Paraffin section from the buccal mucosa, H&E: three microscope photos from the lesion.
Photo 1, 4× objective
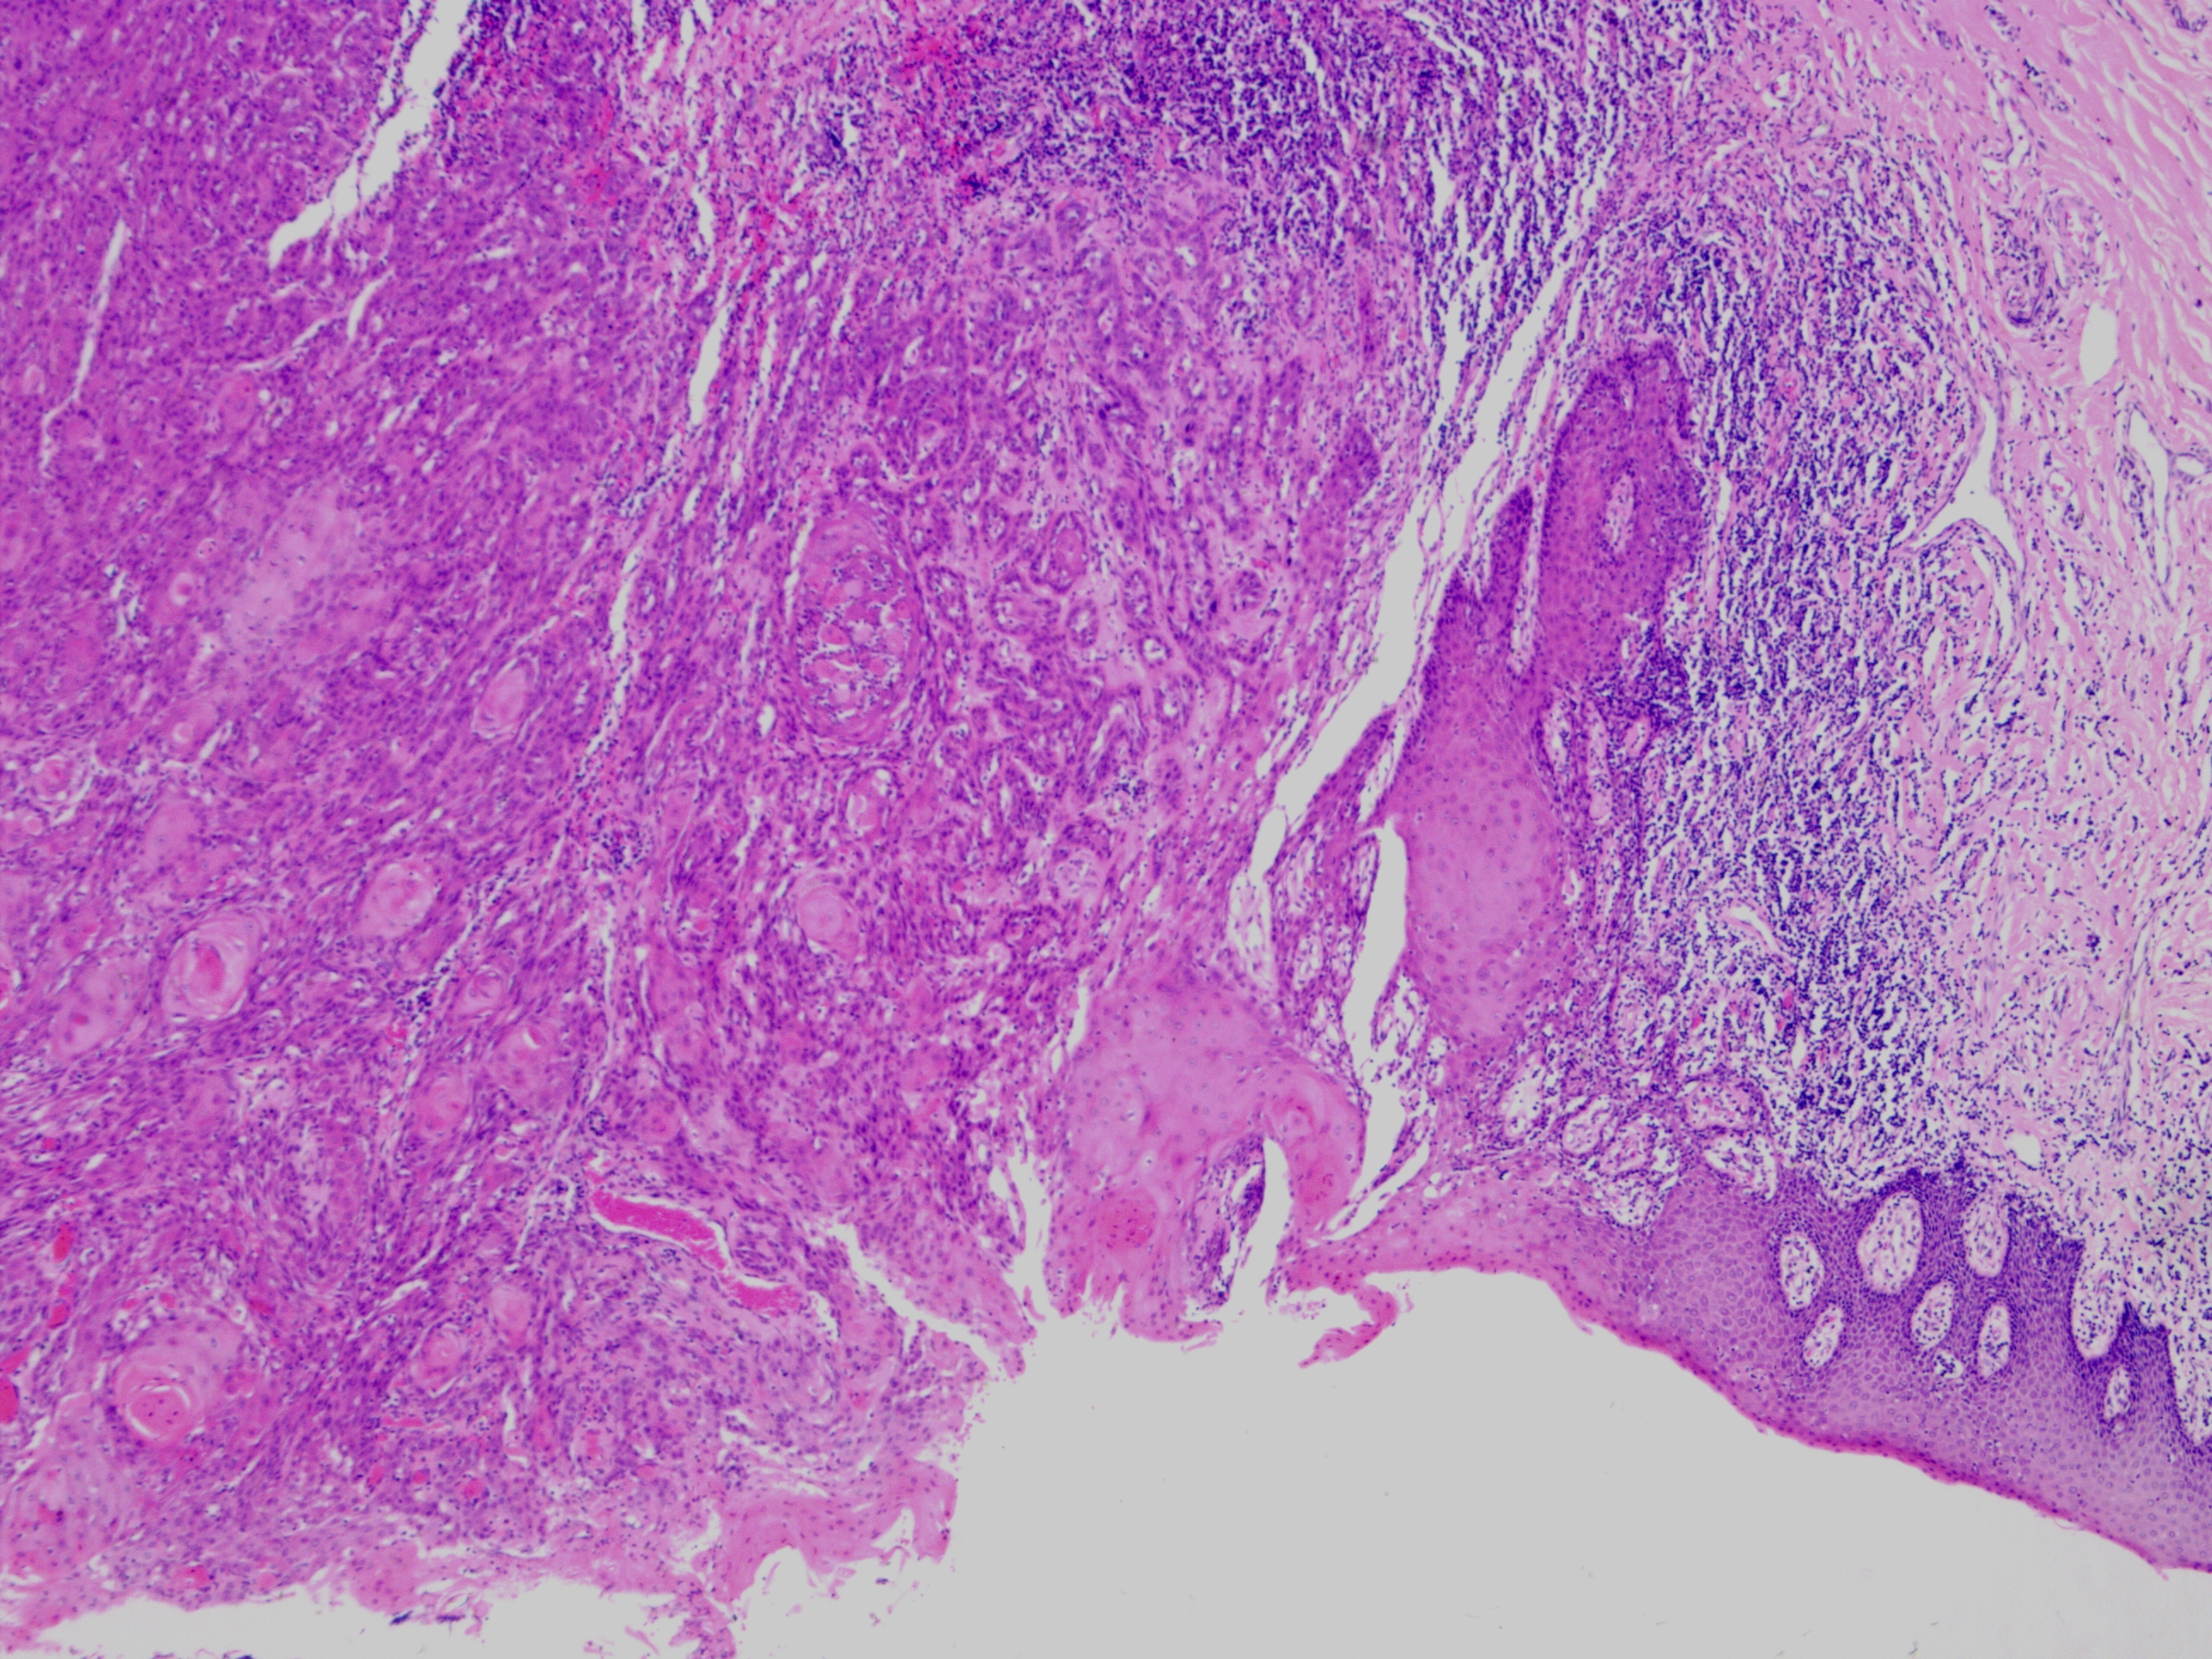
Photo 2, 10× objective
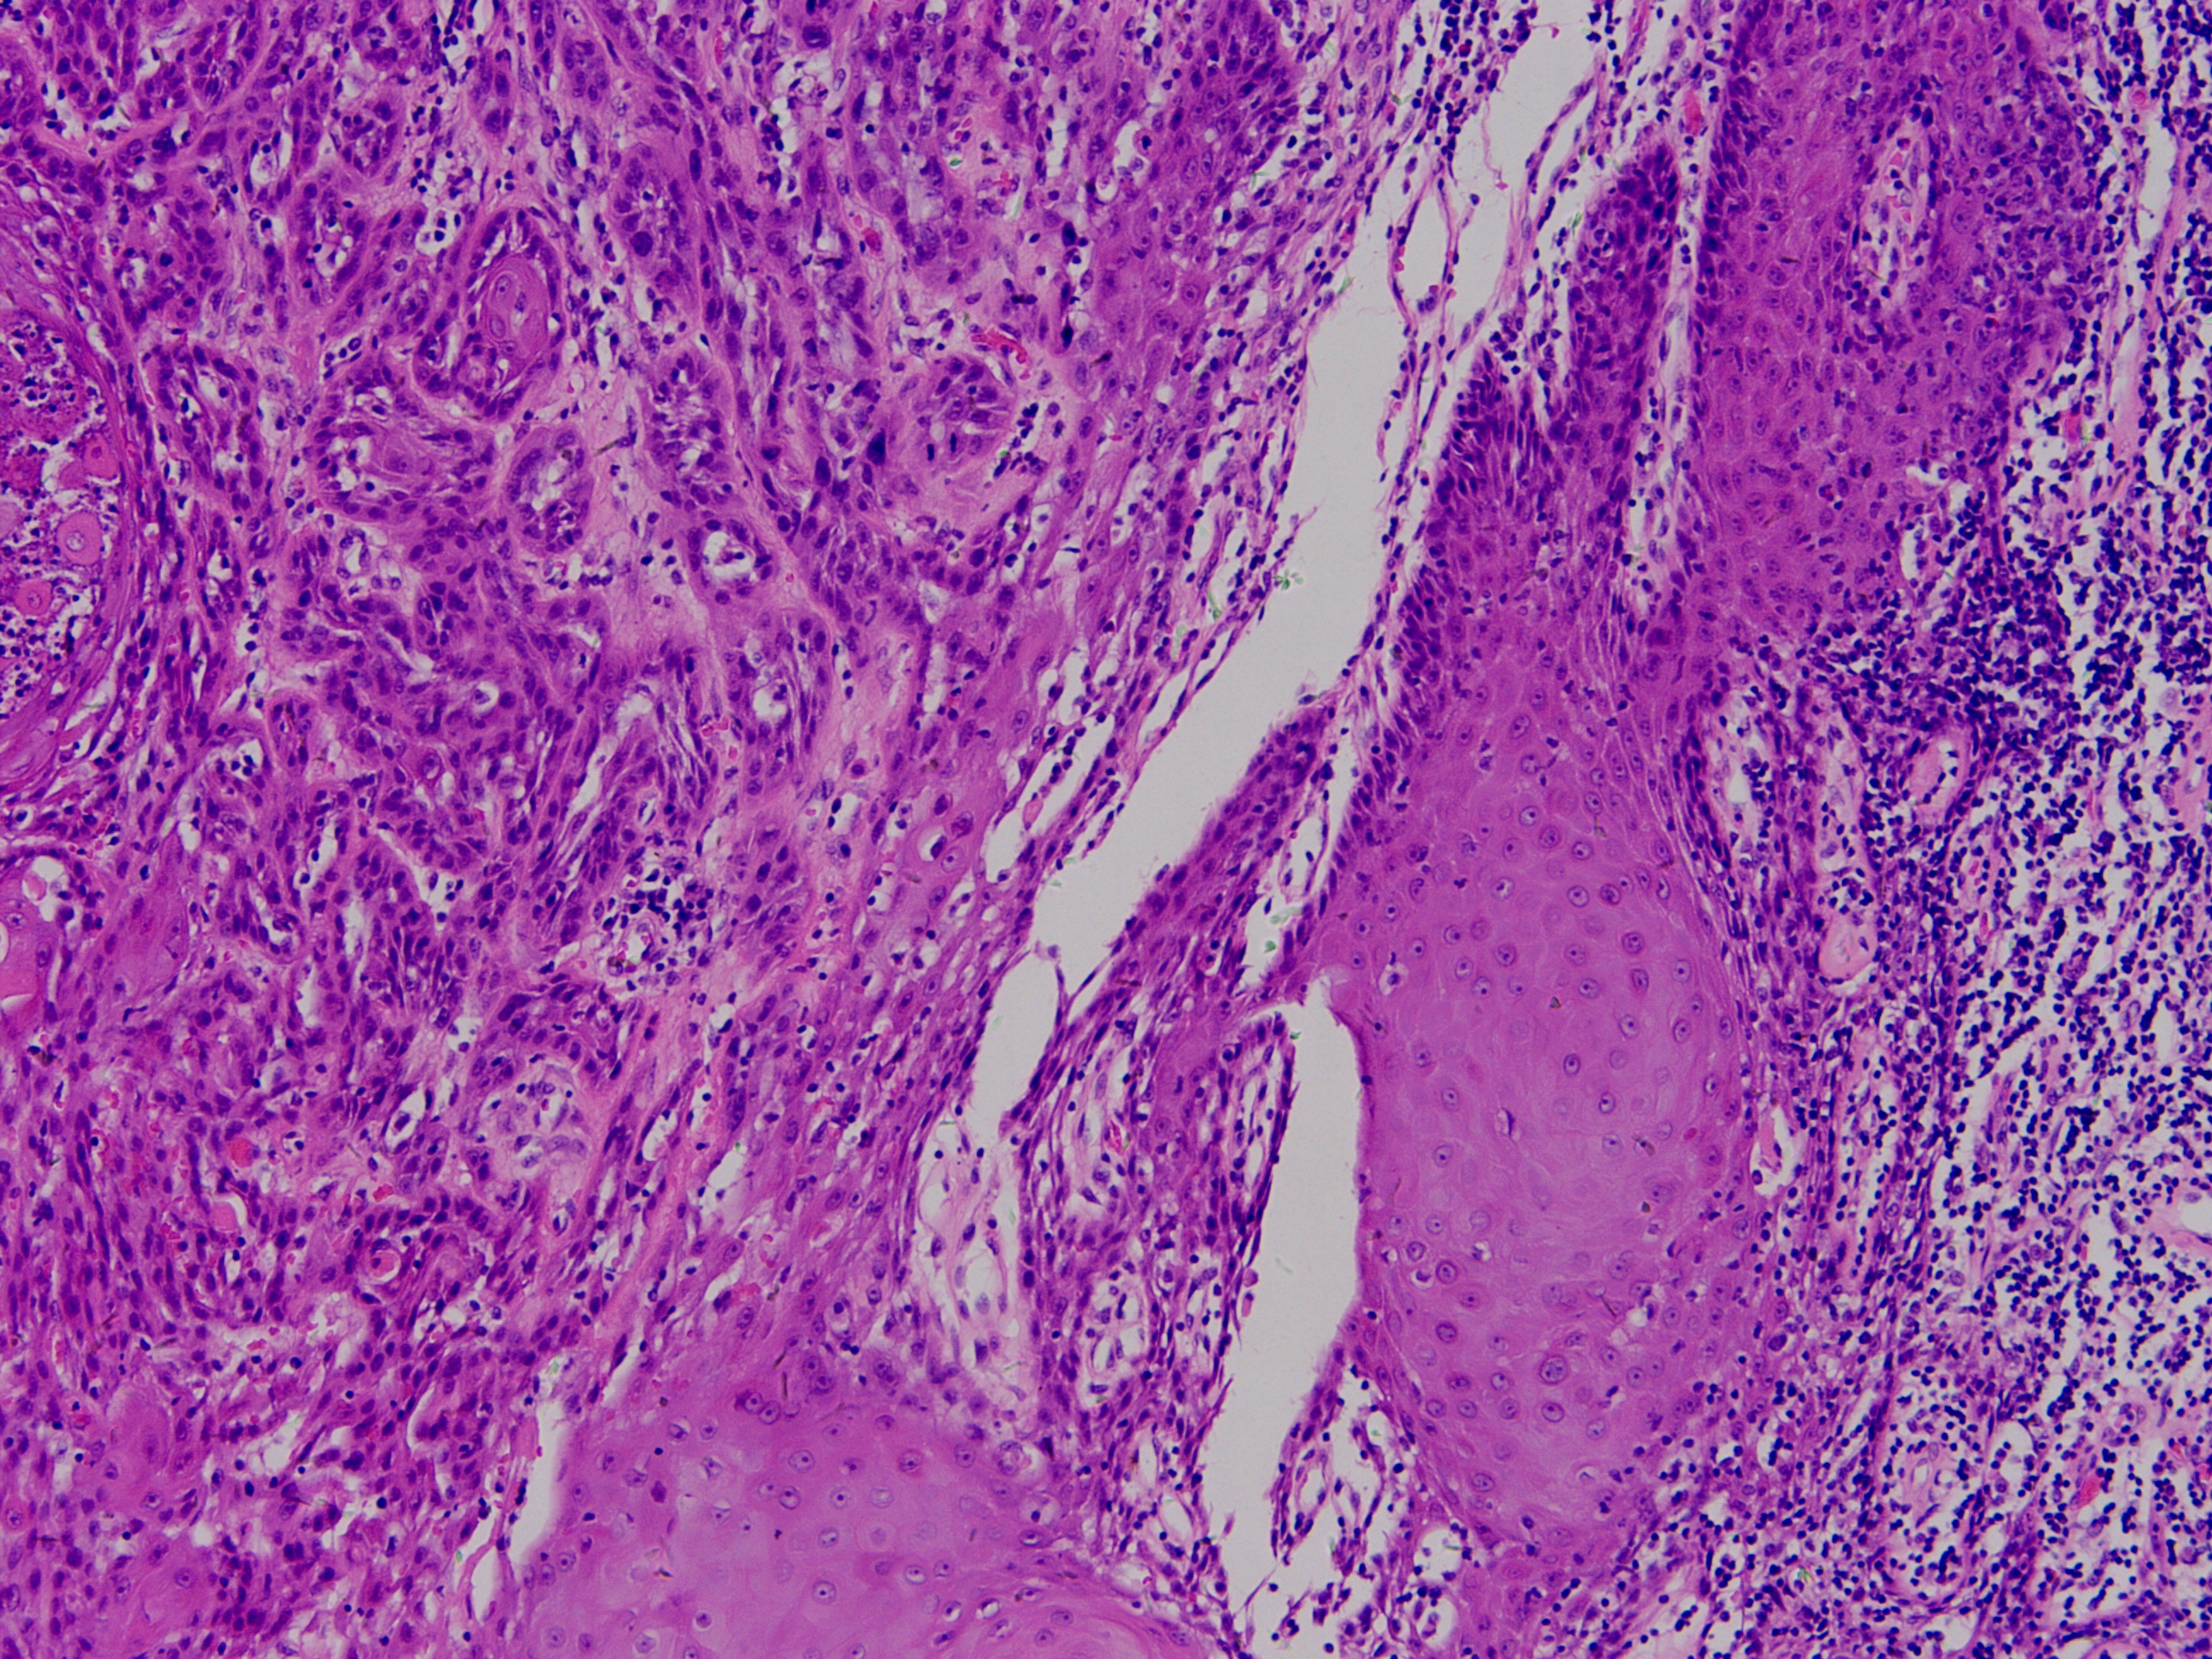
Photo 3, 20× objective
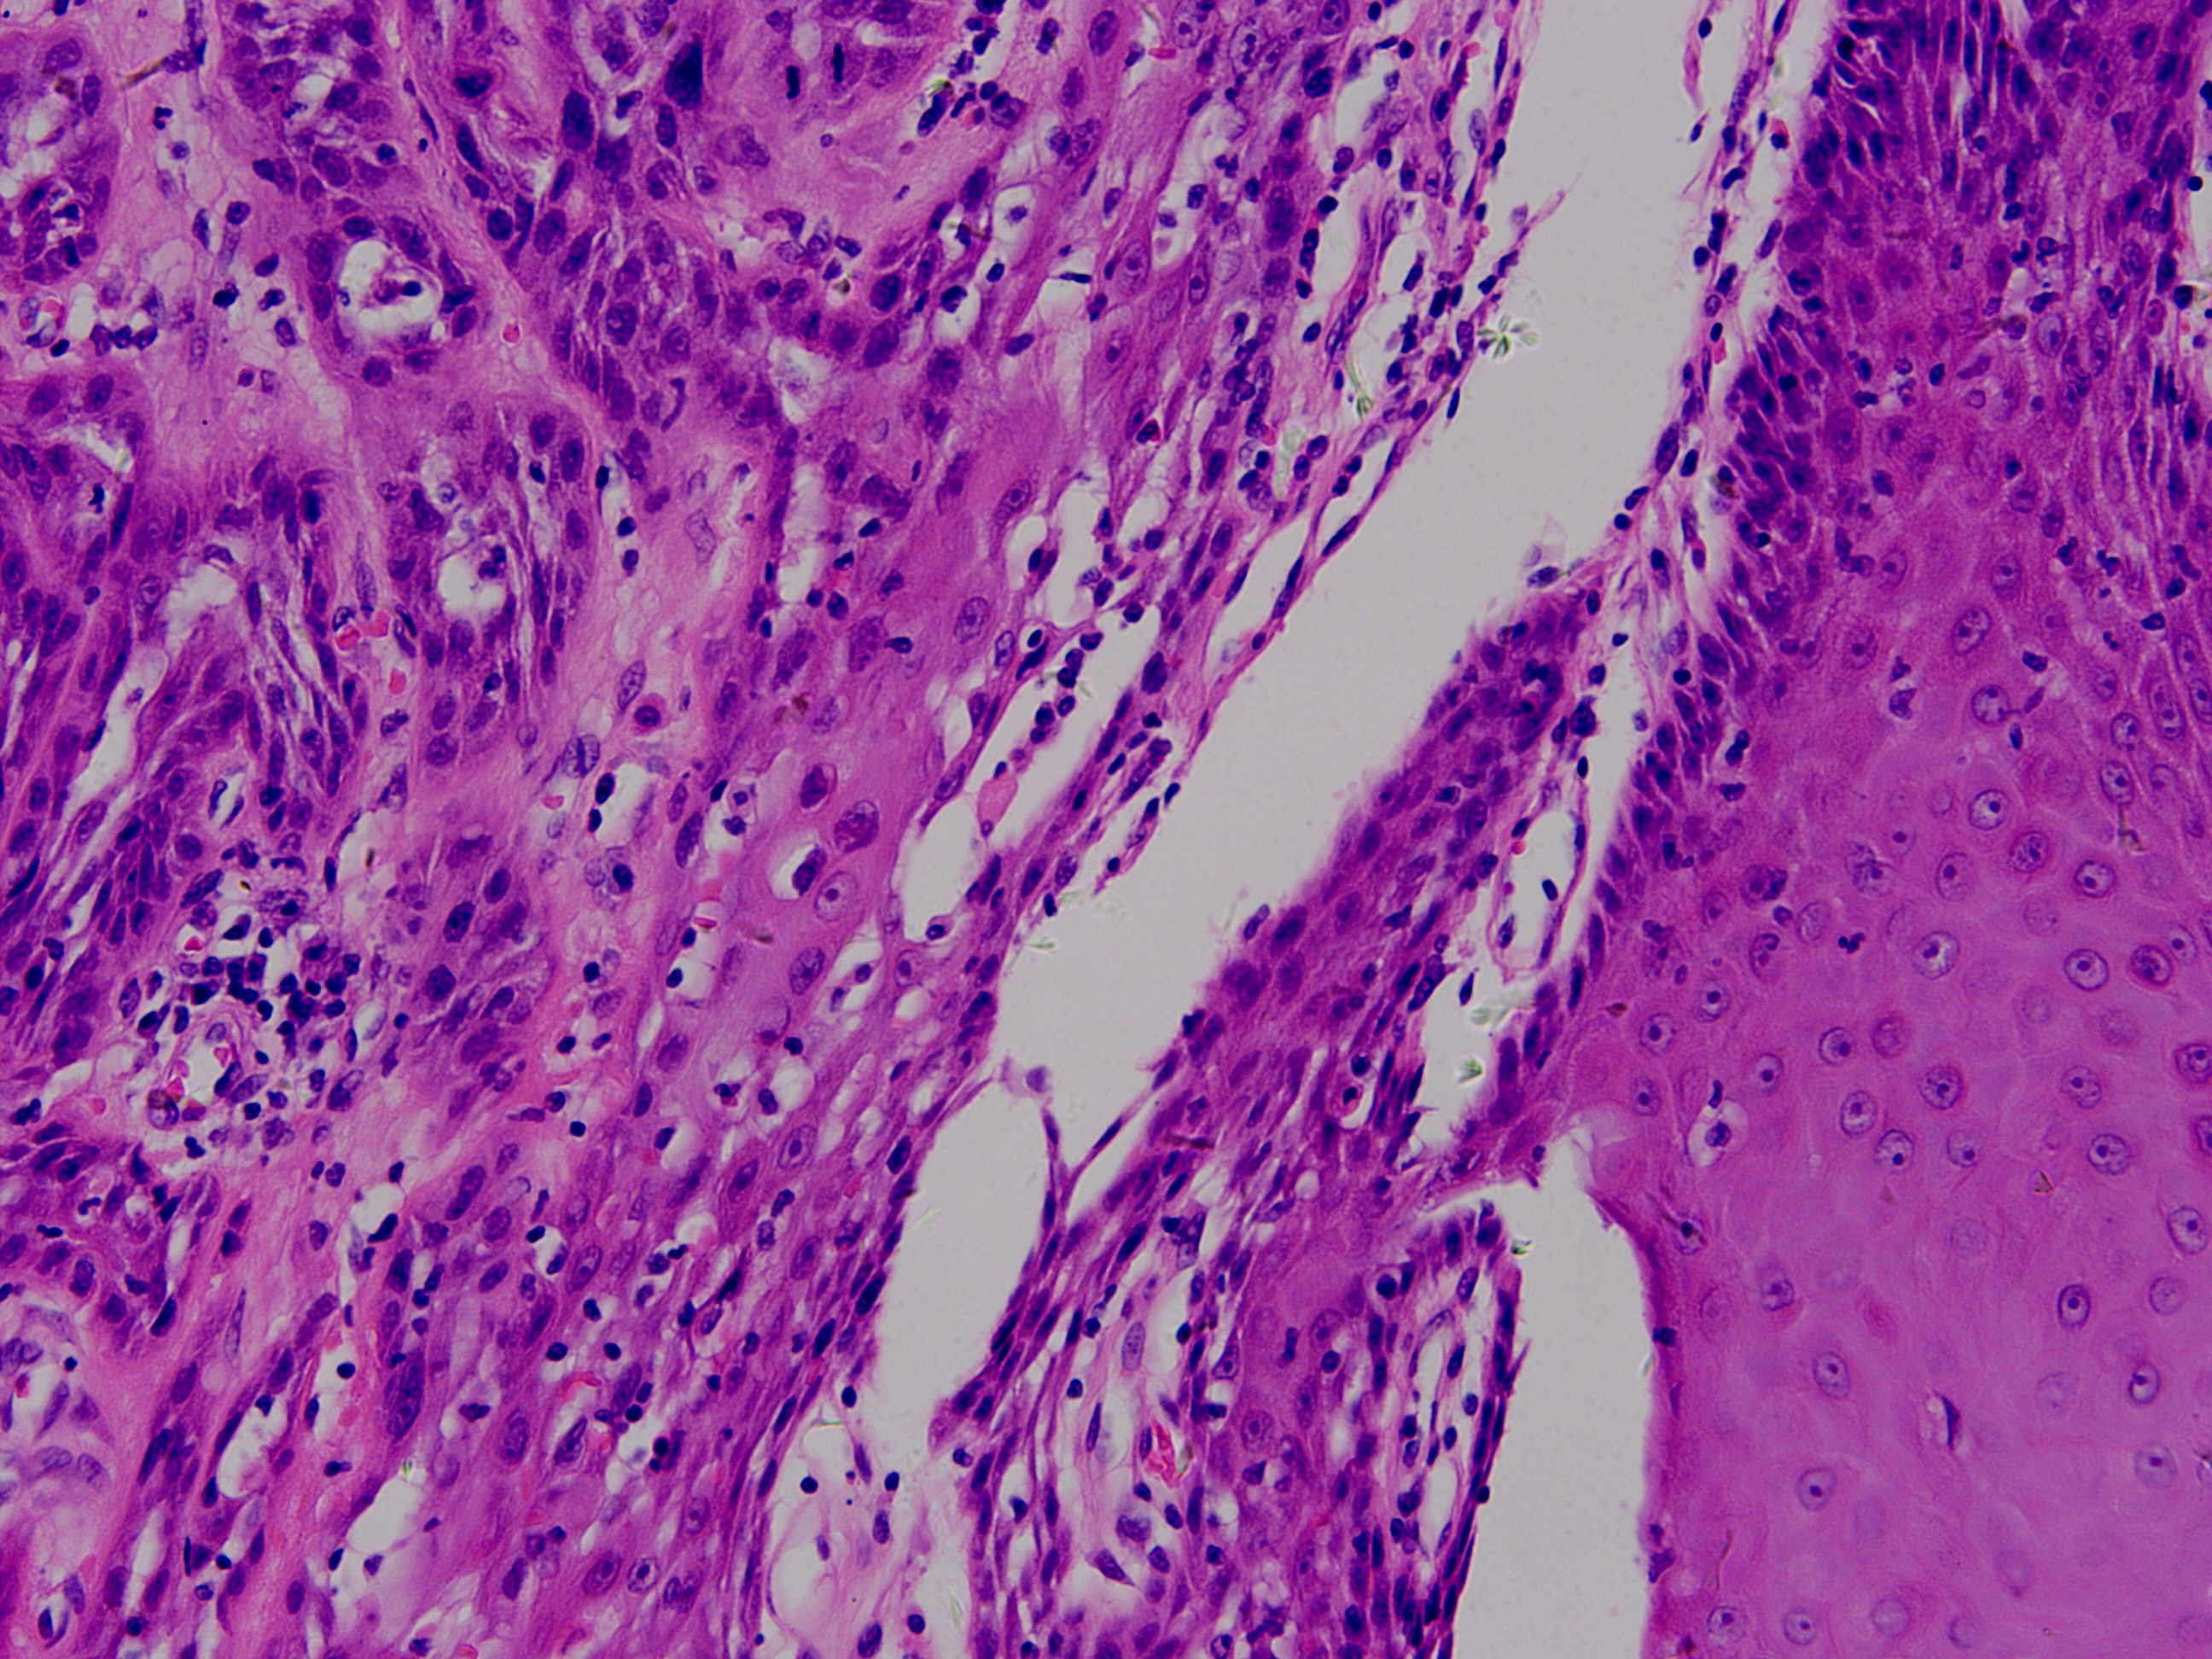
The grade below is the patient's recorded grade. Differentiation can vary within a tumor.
{"diagnosis": "oral squamous cell carcinoma", "differentiation": "well differentiated"}